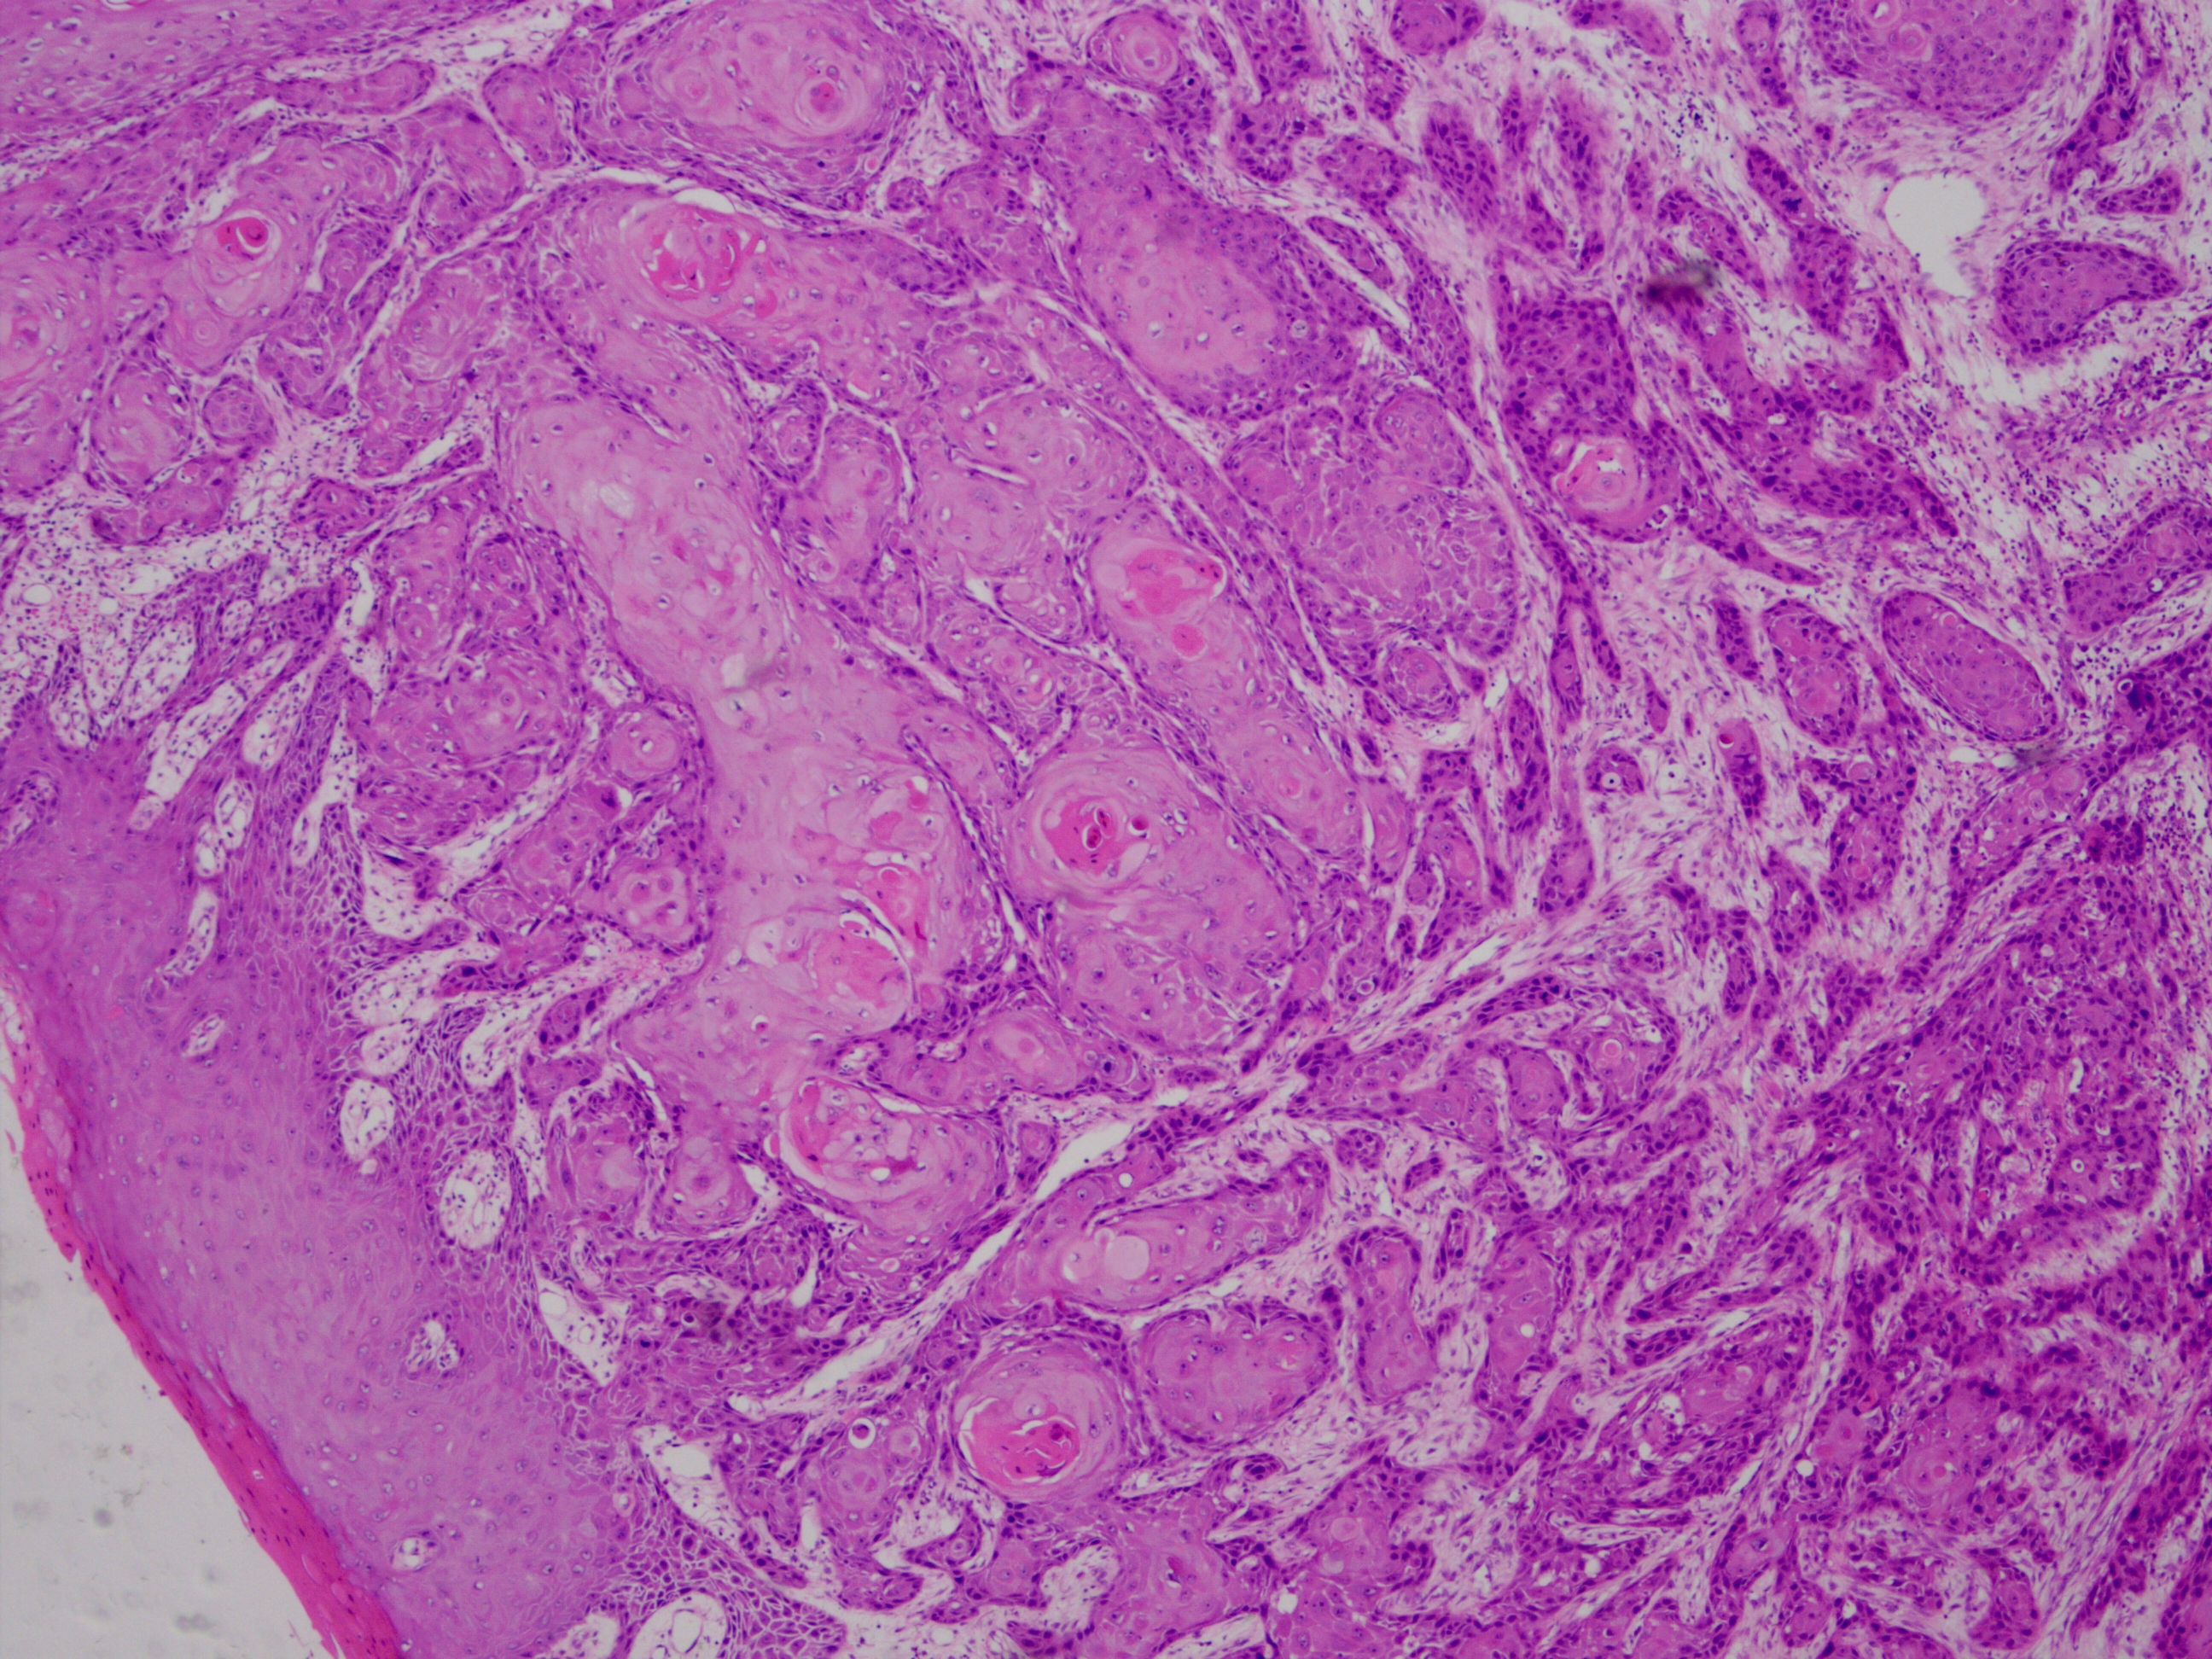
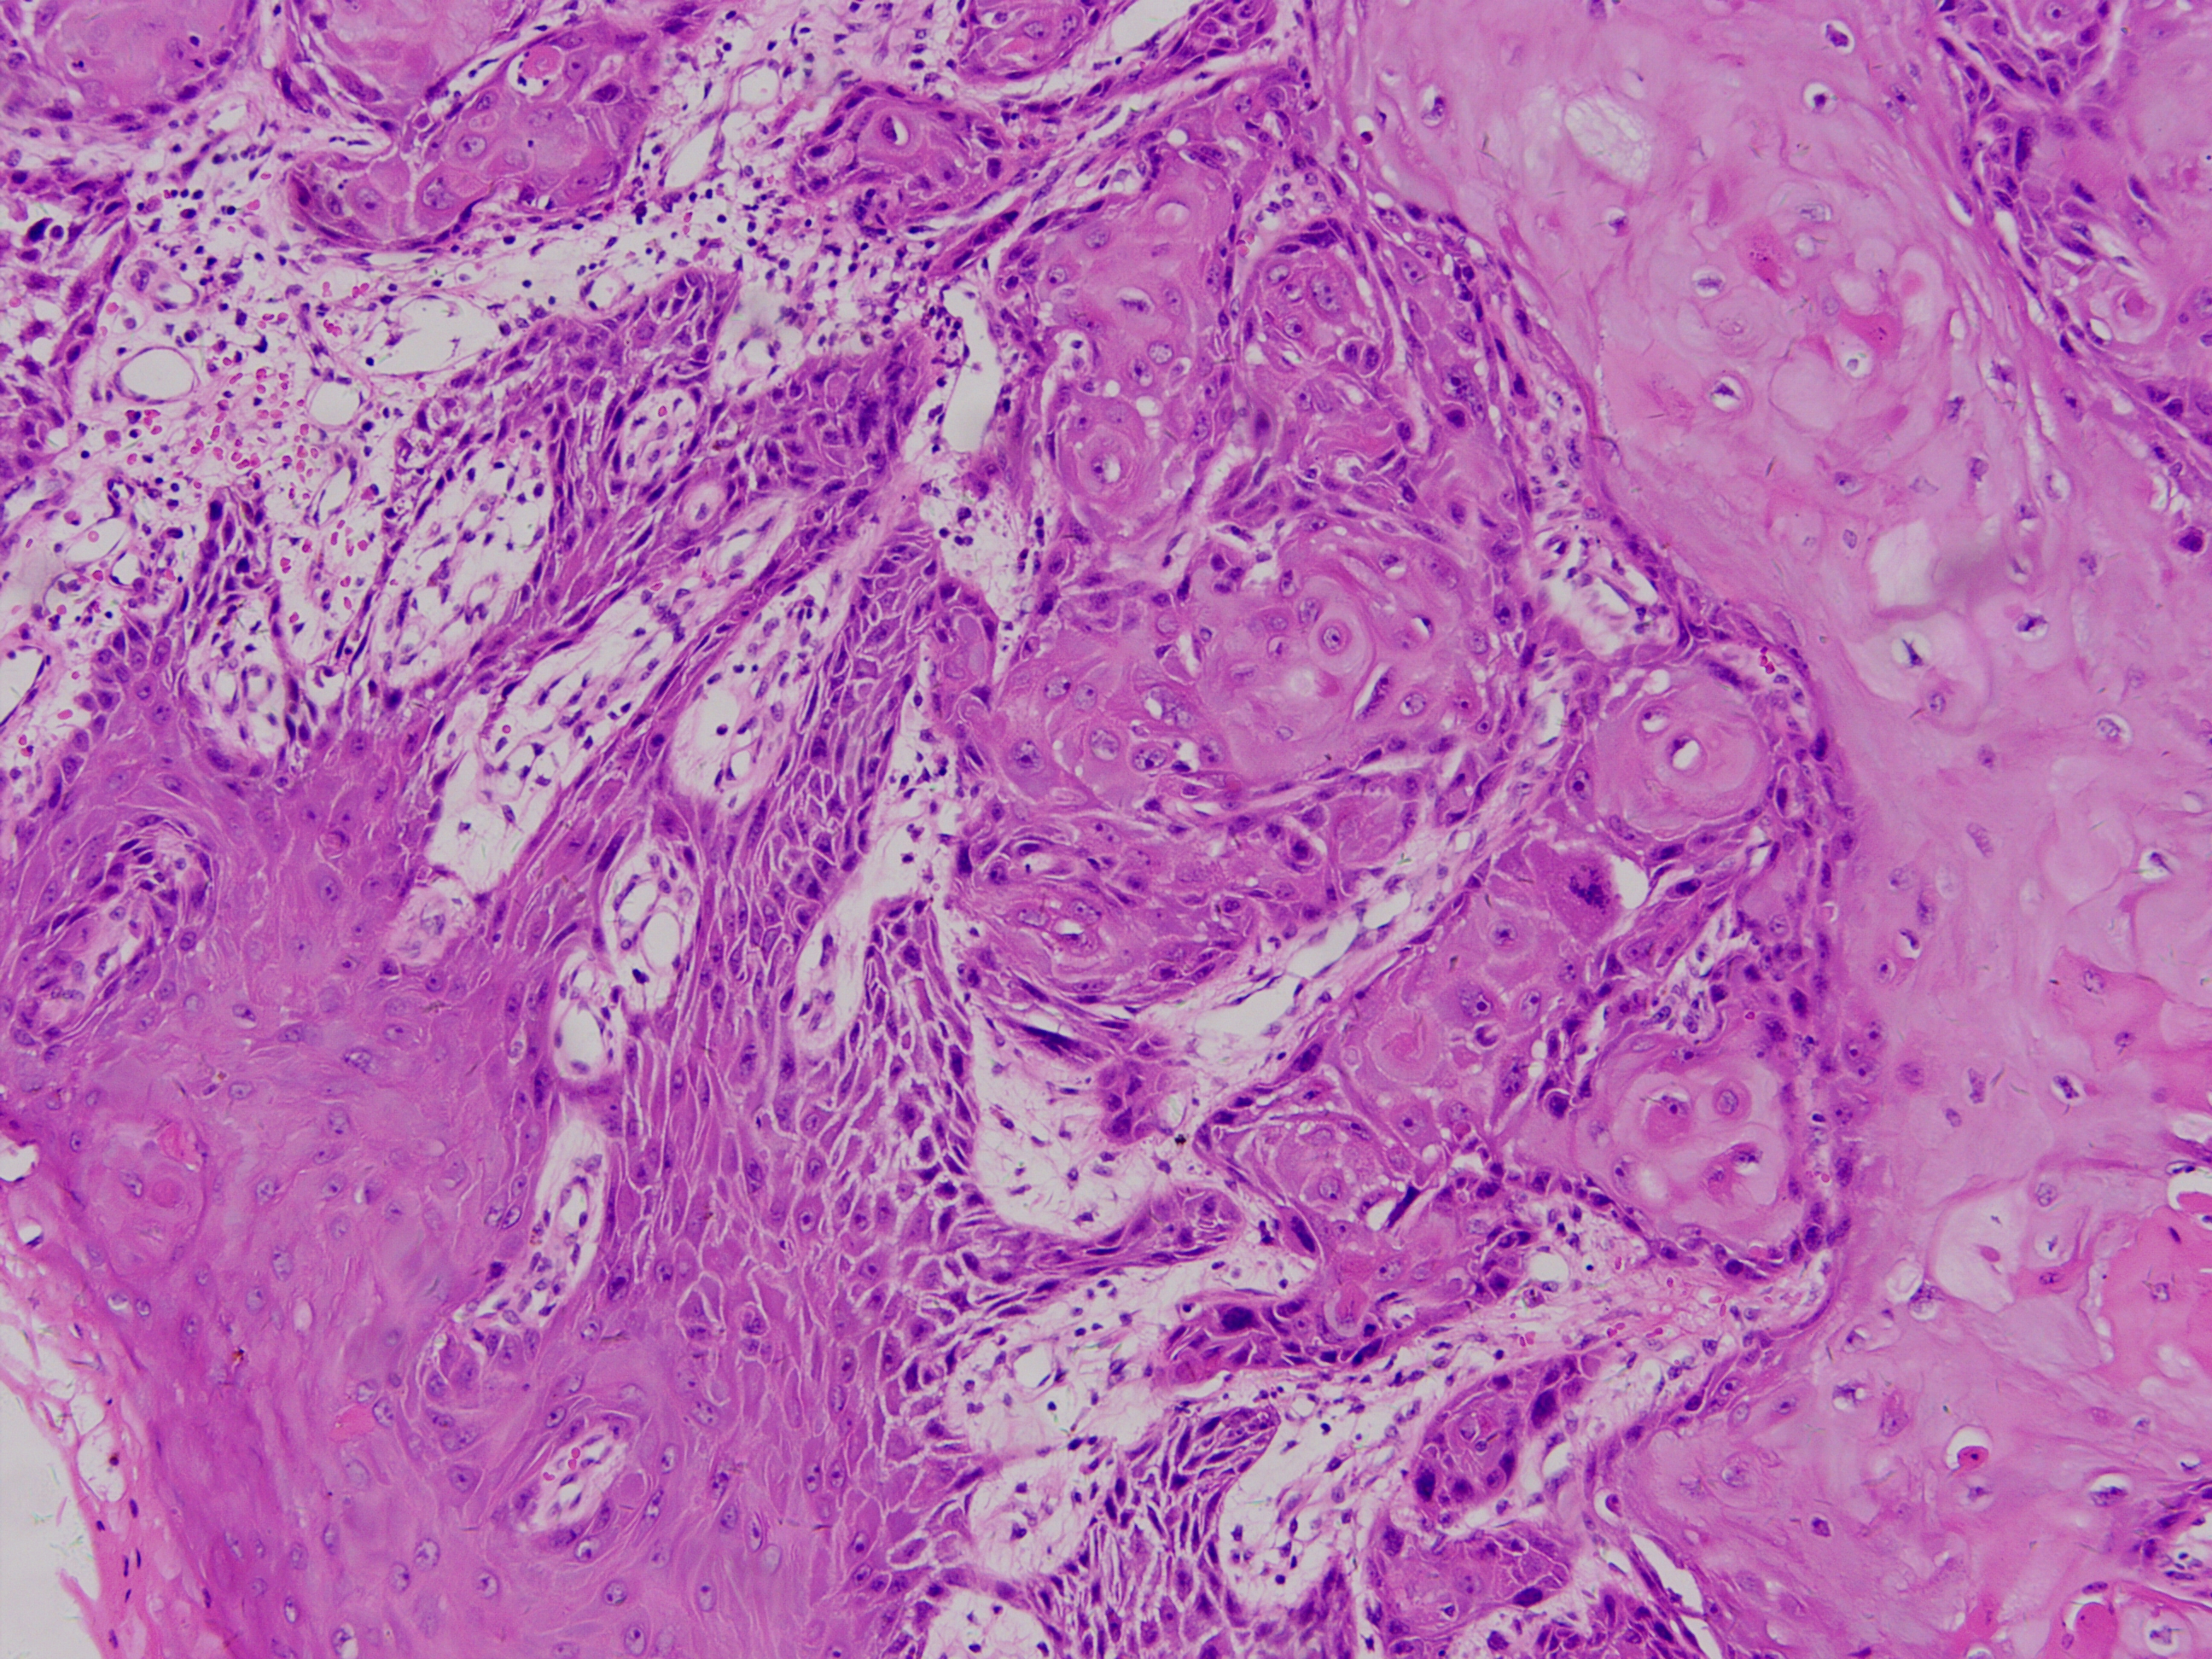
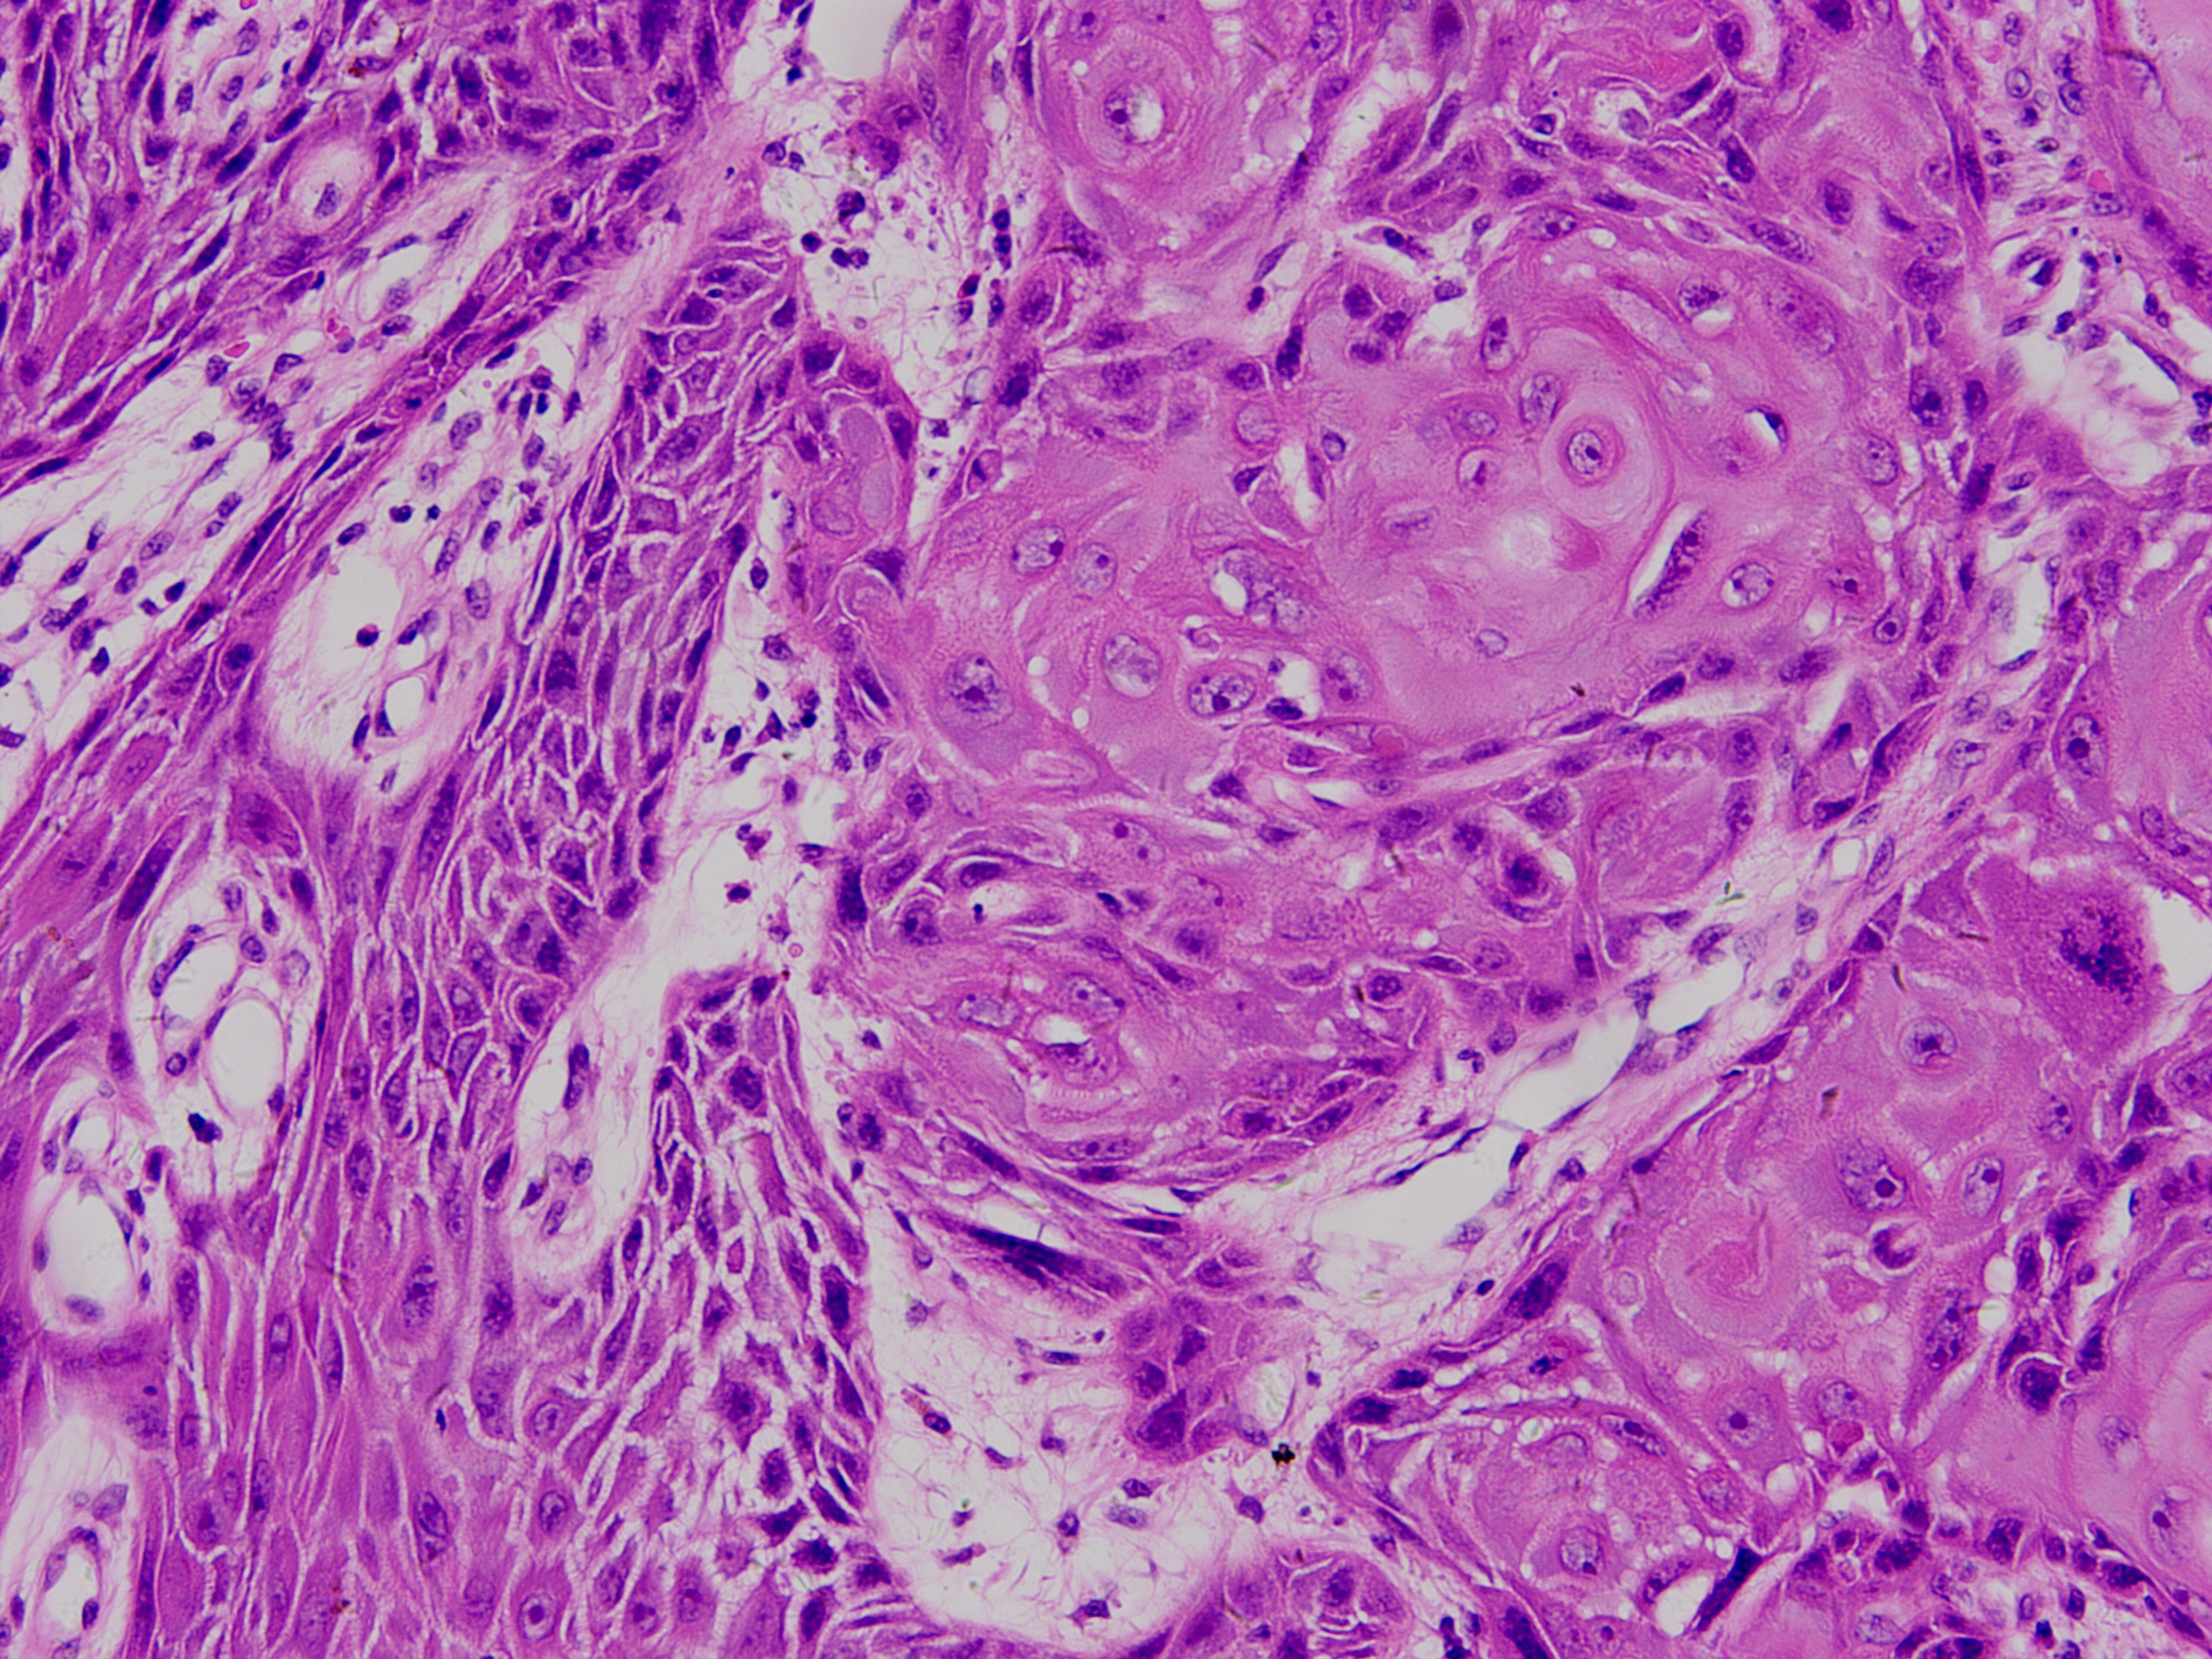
Hematoxylin and eosin section from the oropharynx or palate, with the lesion photographed through the microscope using 4x, 10x and 20x objectives, in that order.
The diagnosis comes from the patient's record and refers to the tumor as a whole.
The tumor was diagnosed as squamous cell carcinoma of the oropharynx or palate.